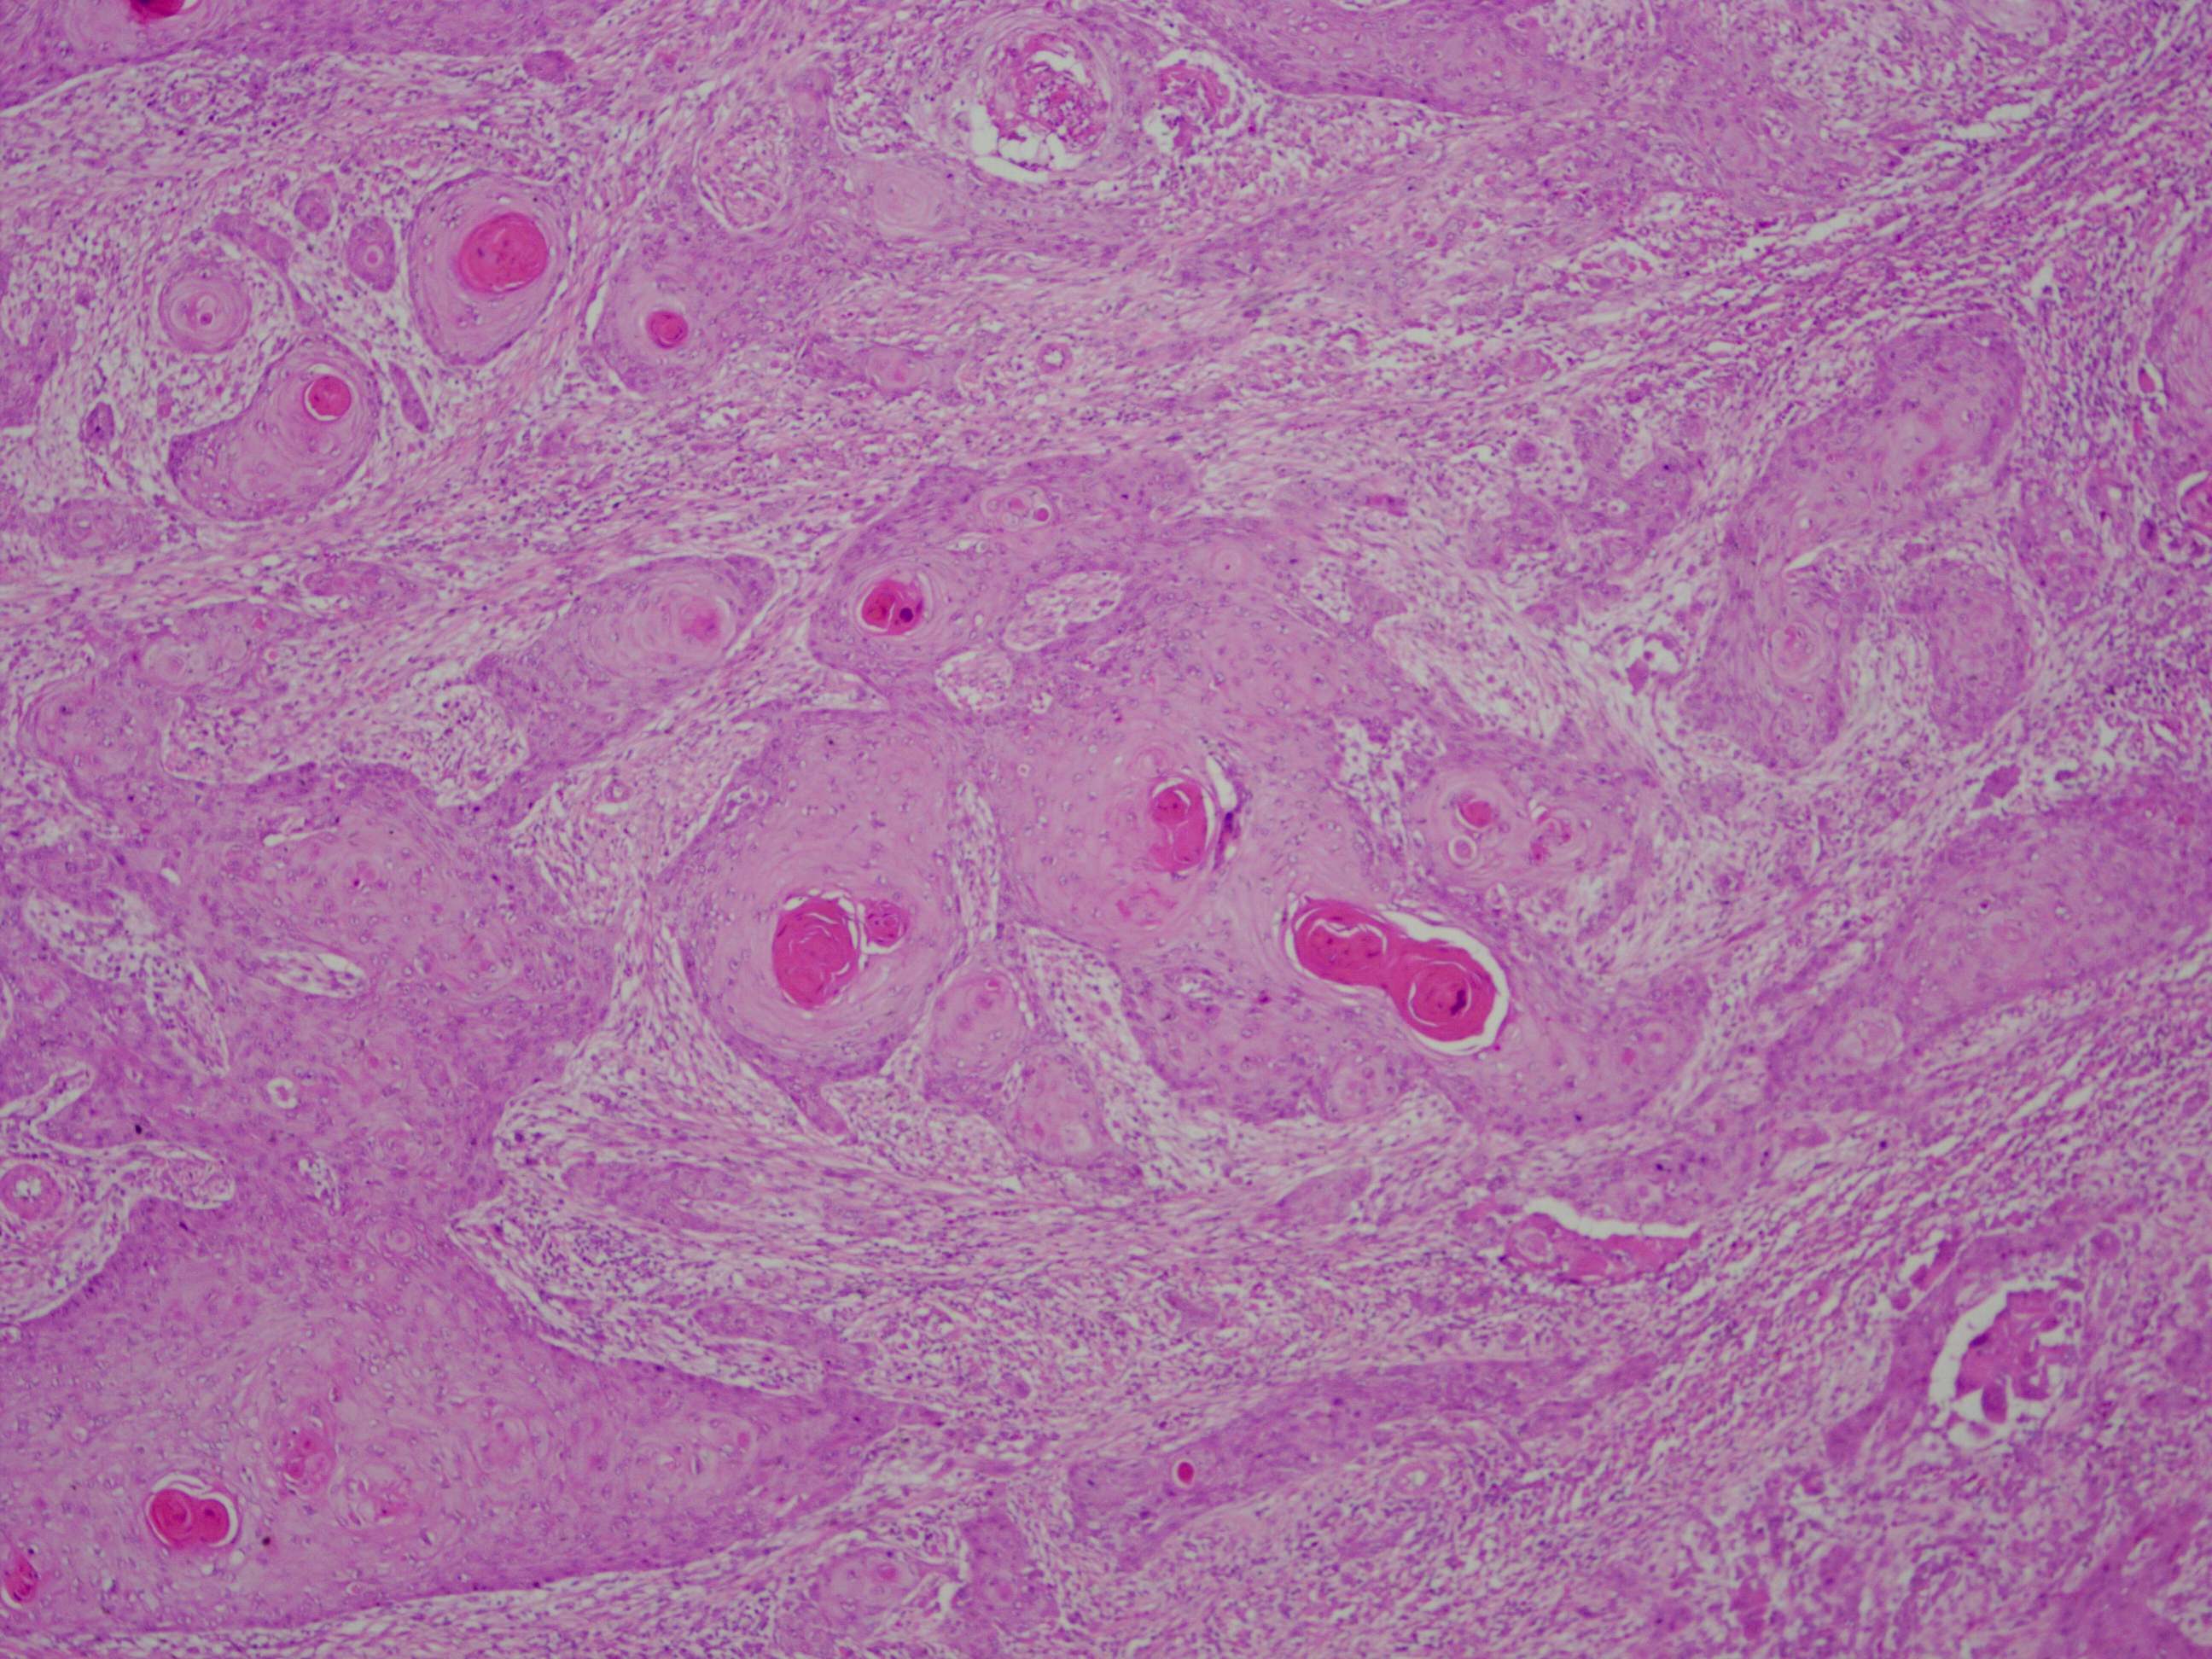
(H&E, ×40)
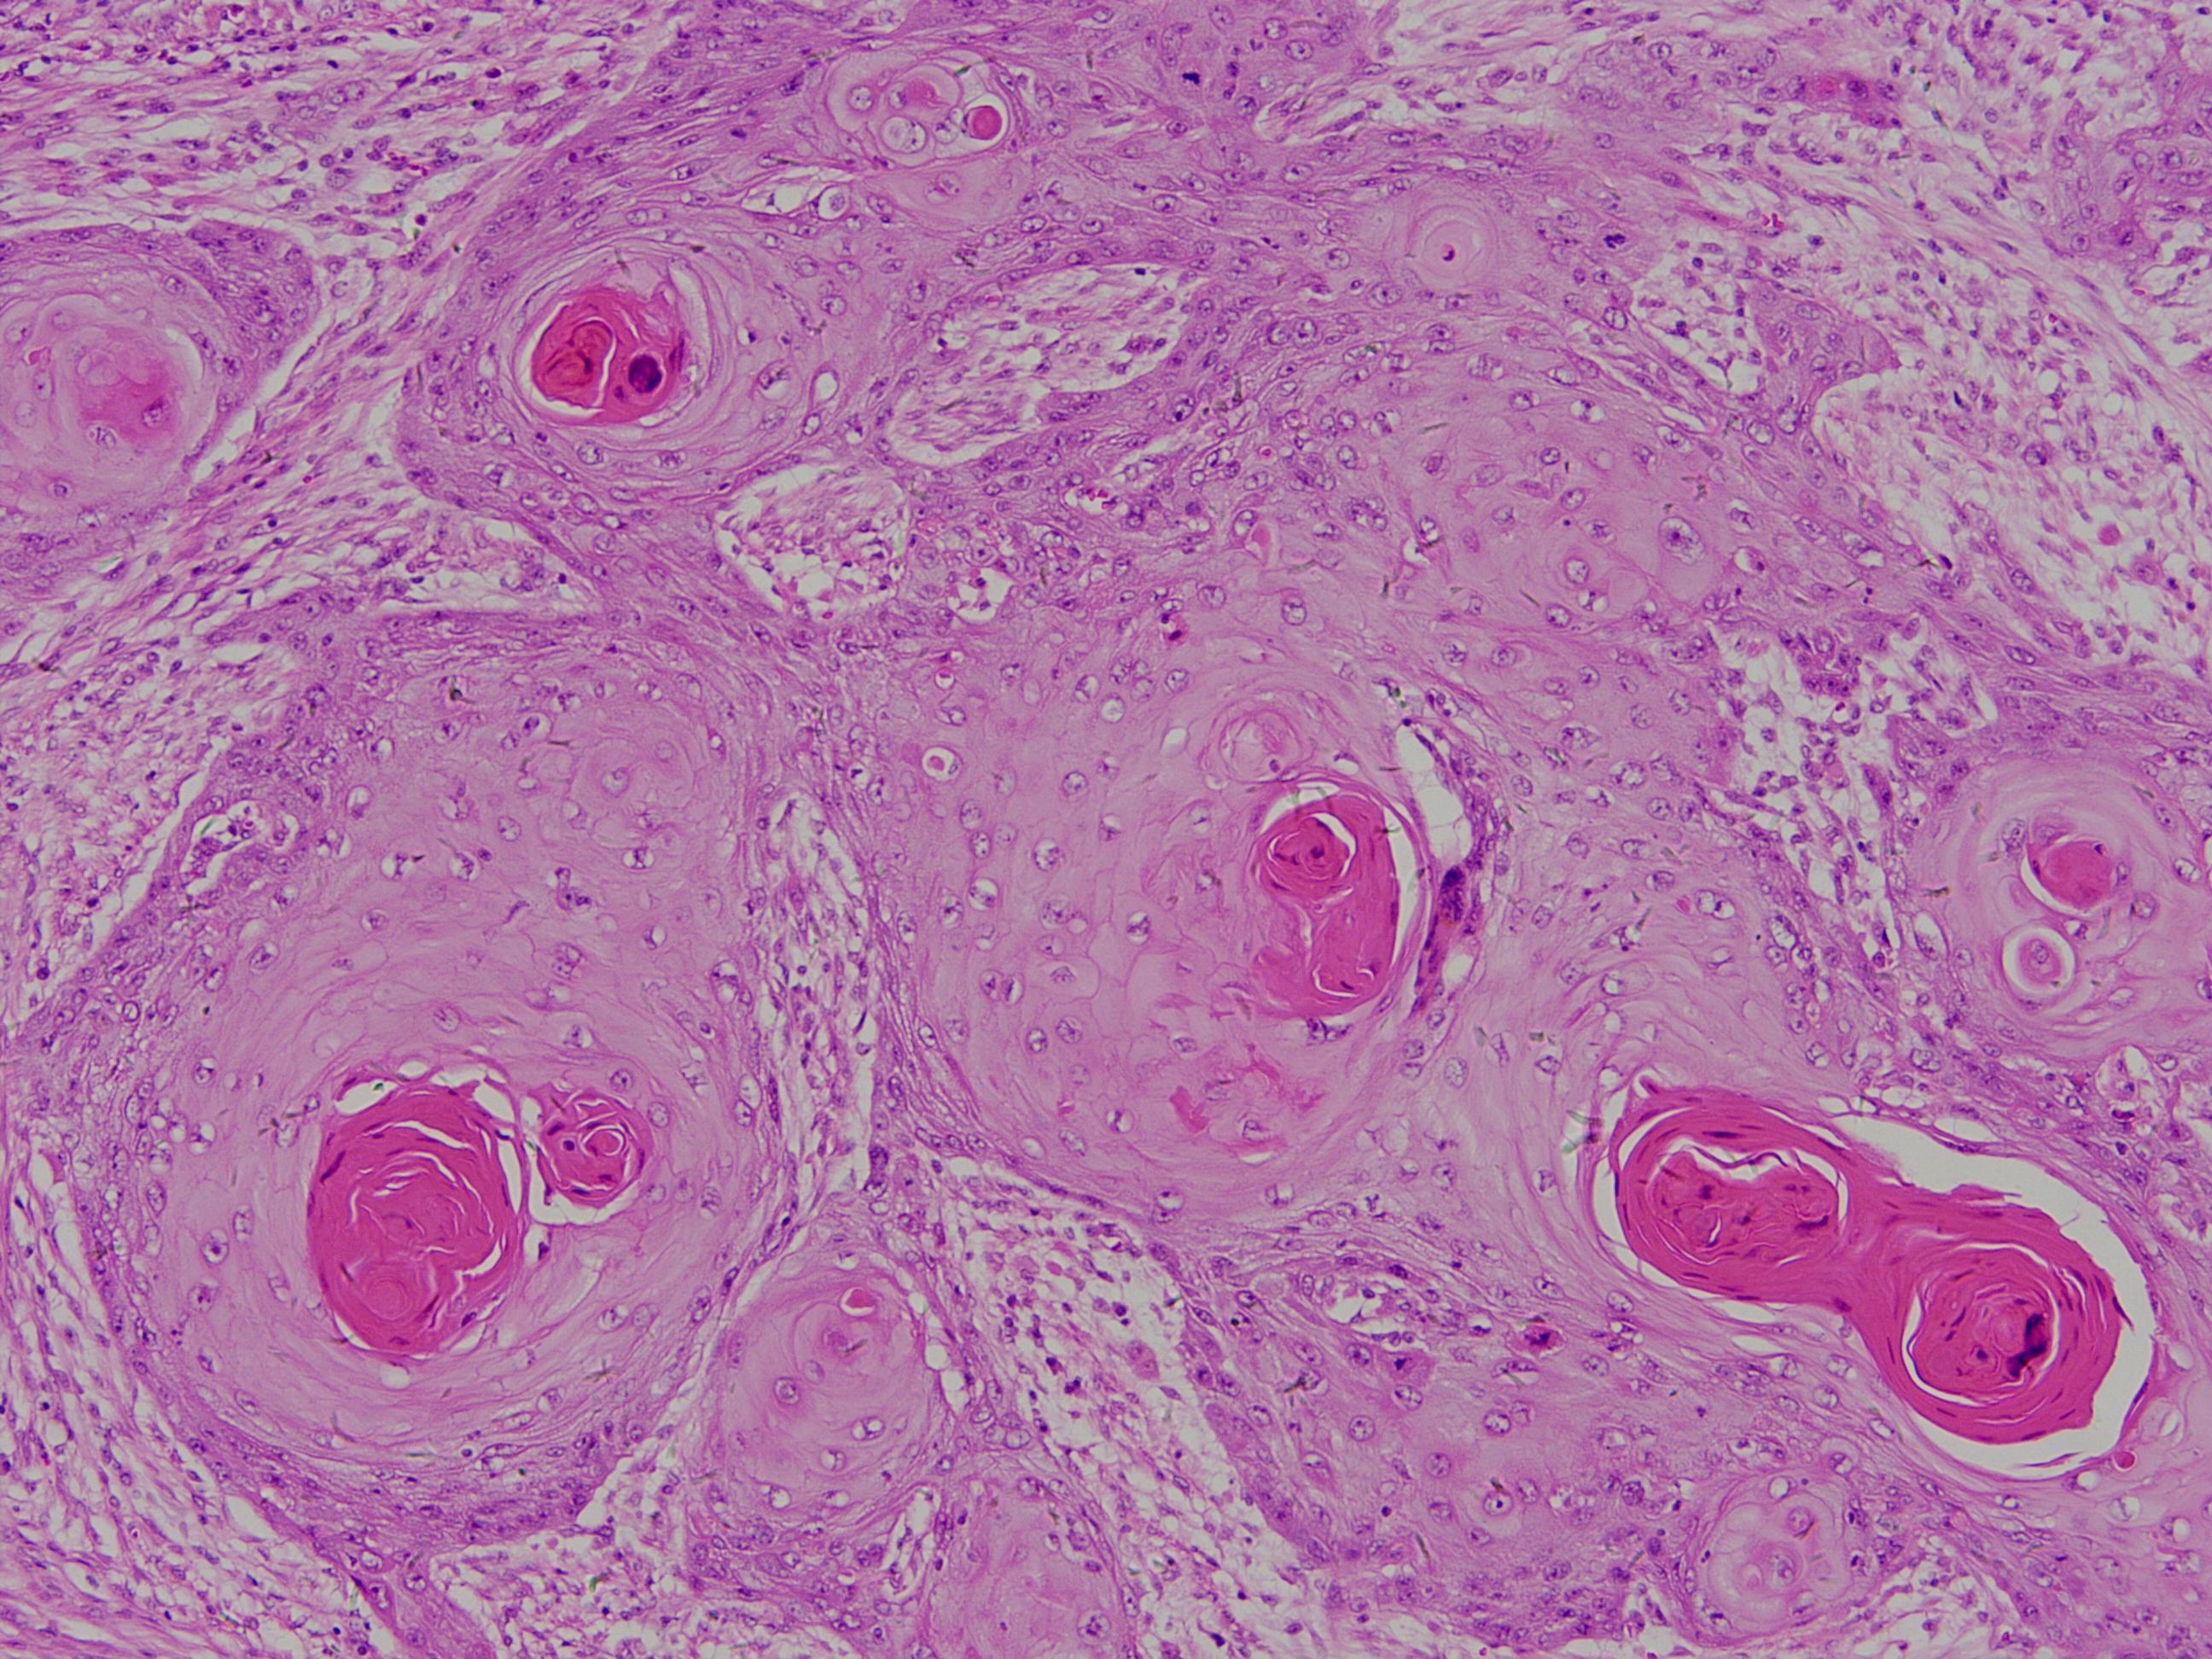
(H&E, ×100)
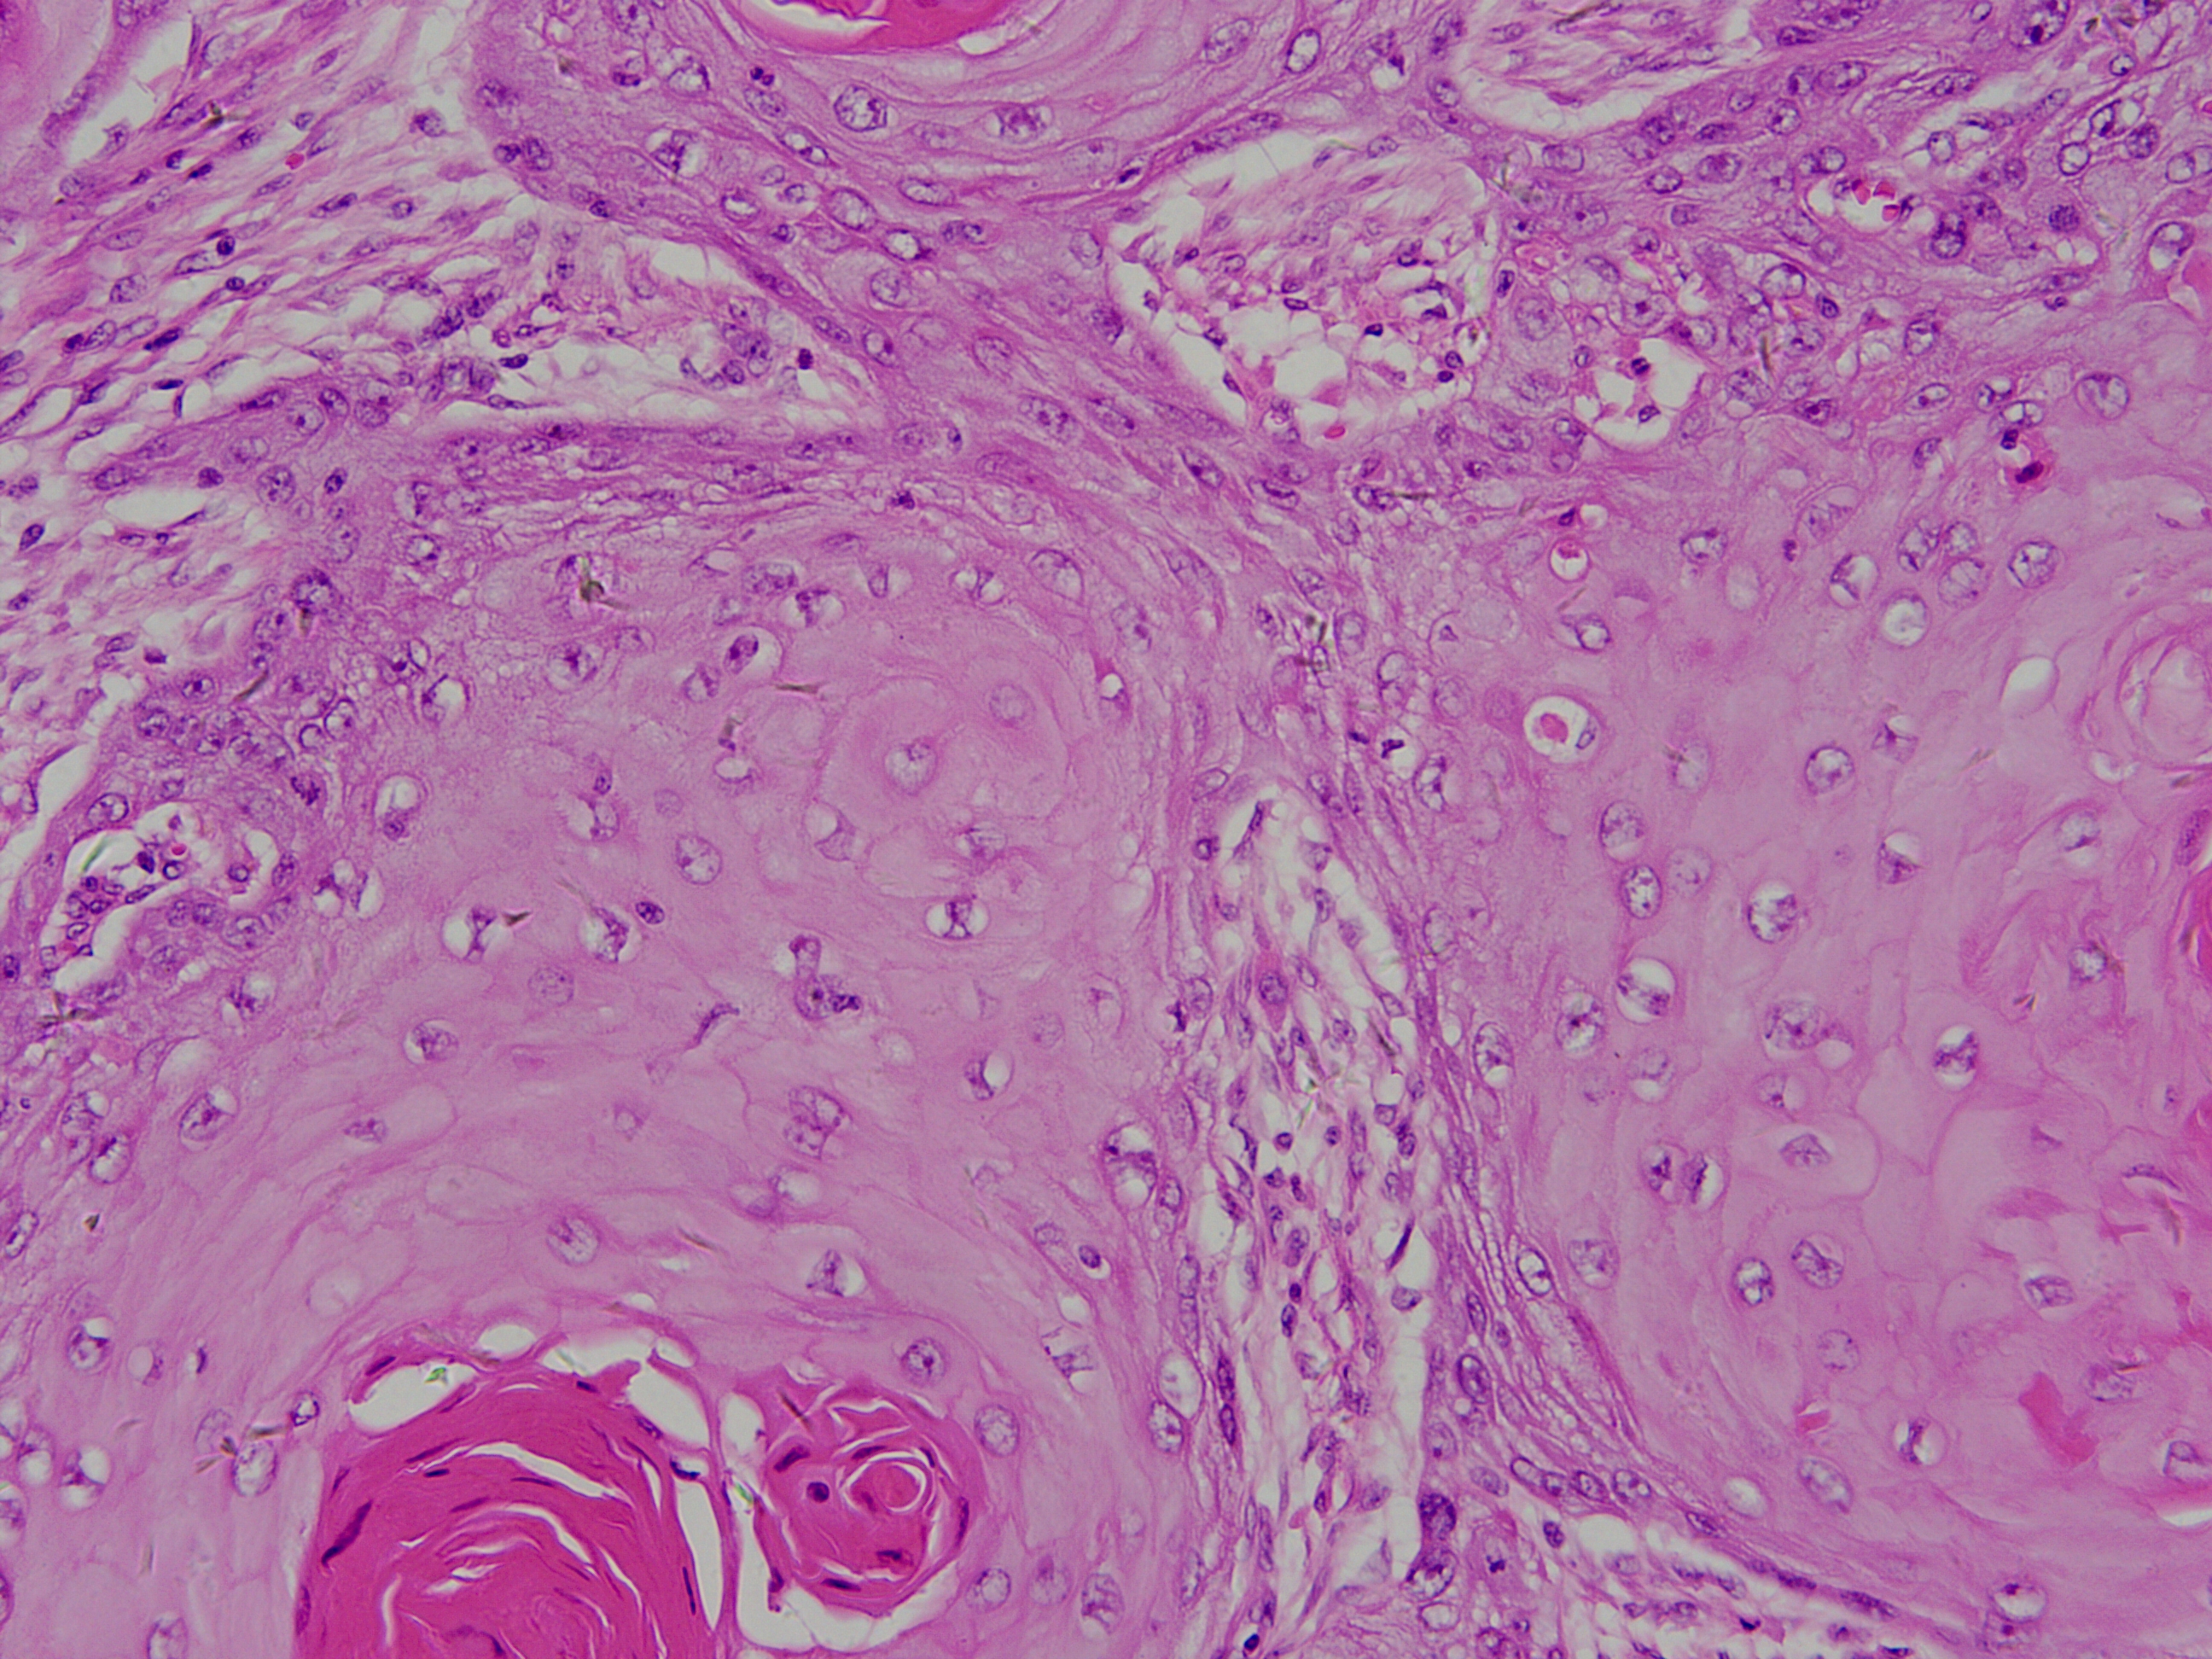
(H&E, ×200)
Paraffin section from the tongue, H&E: three microscope photos from the tumor core.
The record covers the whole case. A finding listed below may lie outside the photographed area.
{"diagnosis": "squamous cell carcinoma", "differentiation": "well differentiated", "recorded_in_chart": {"perineural_invasion": false, "vascular_invasion": false, "lymph_node_metastasis": true, "resection_margin": "negative"}}